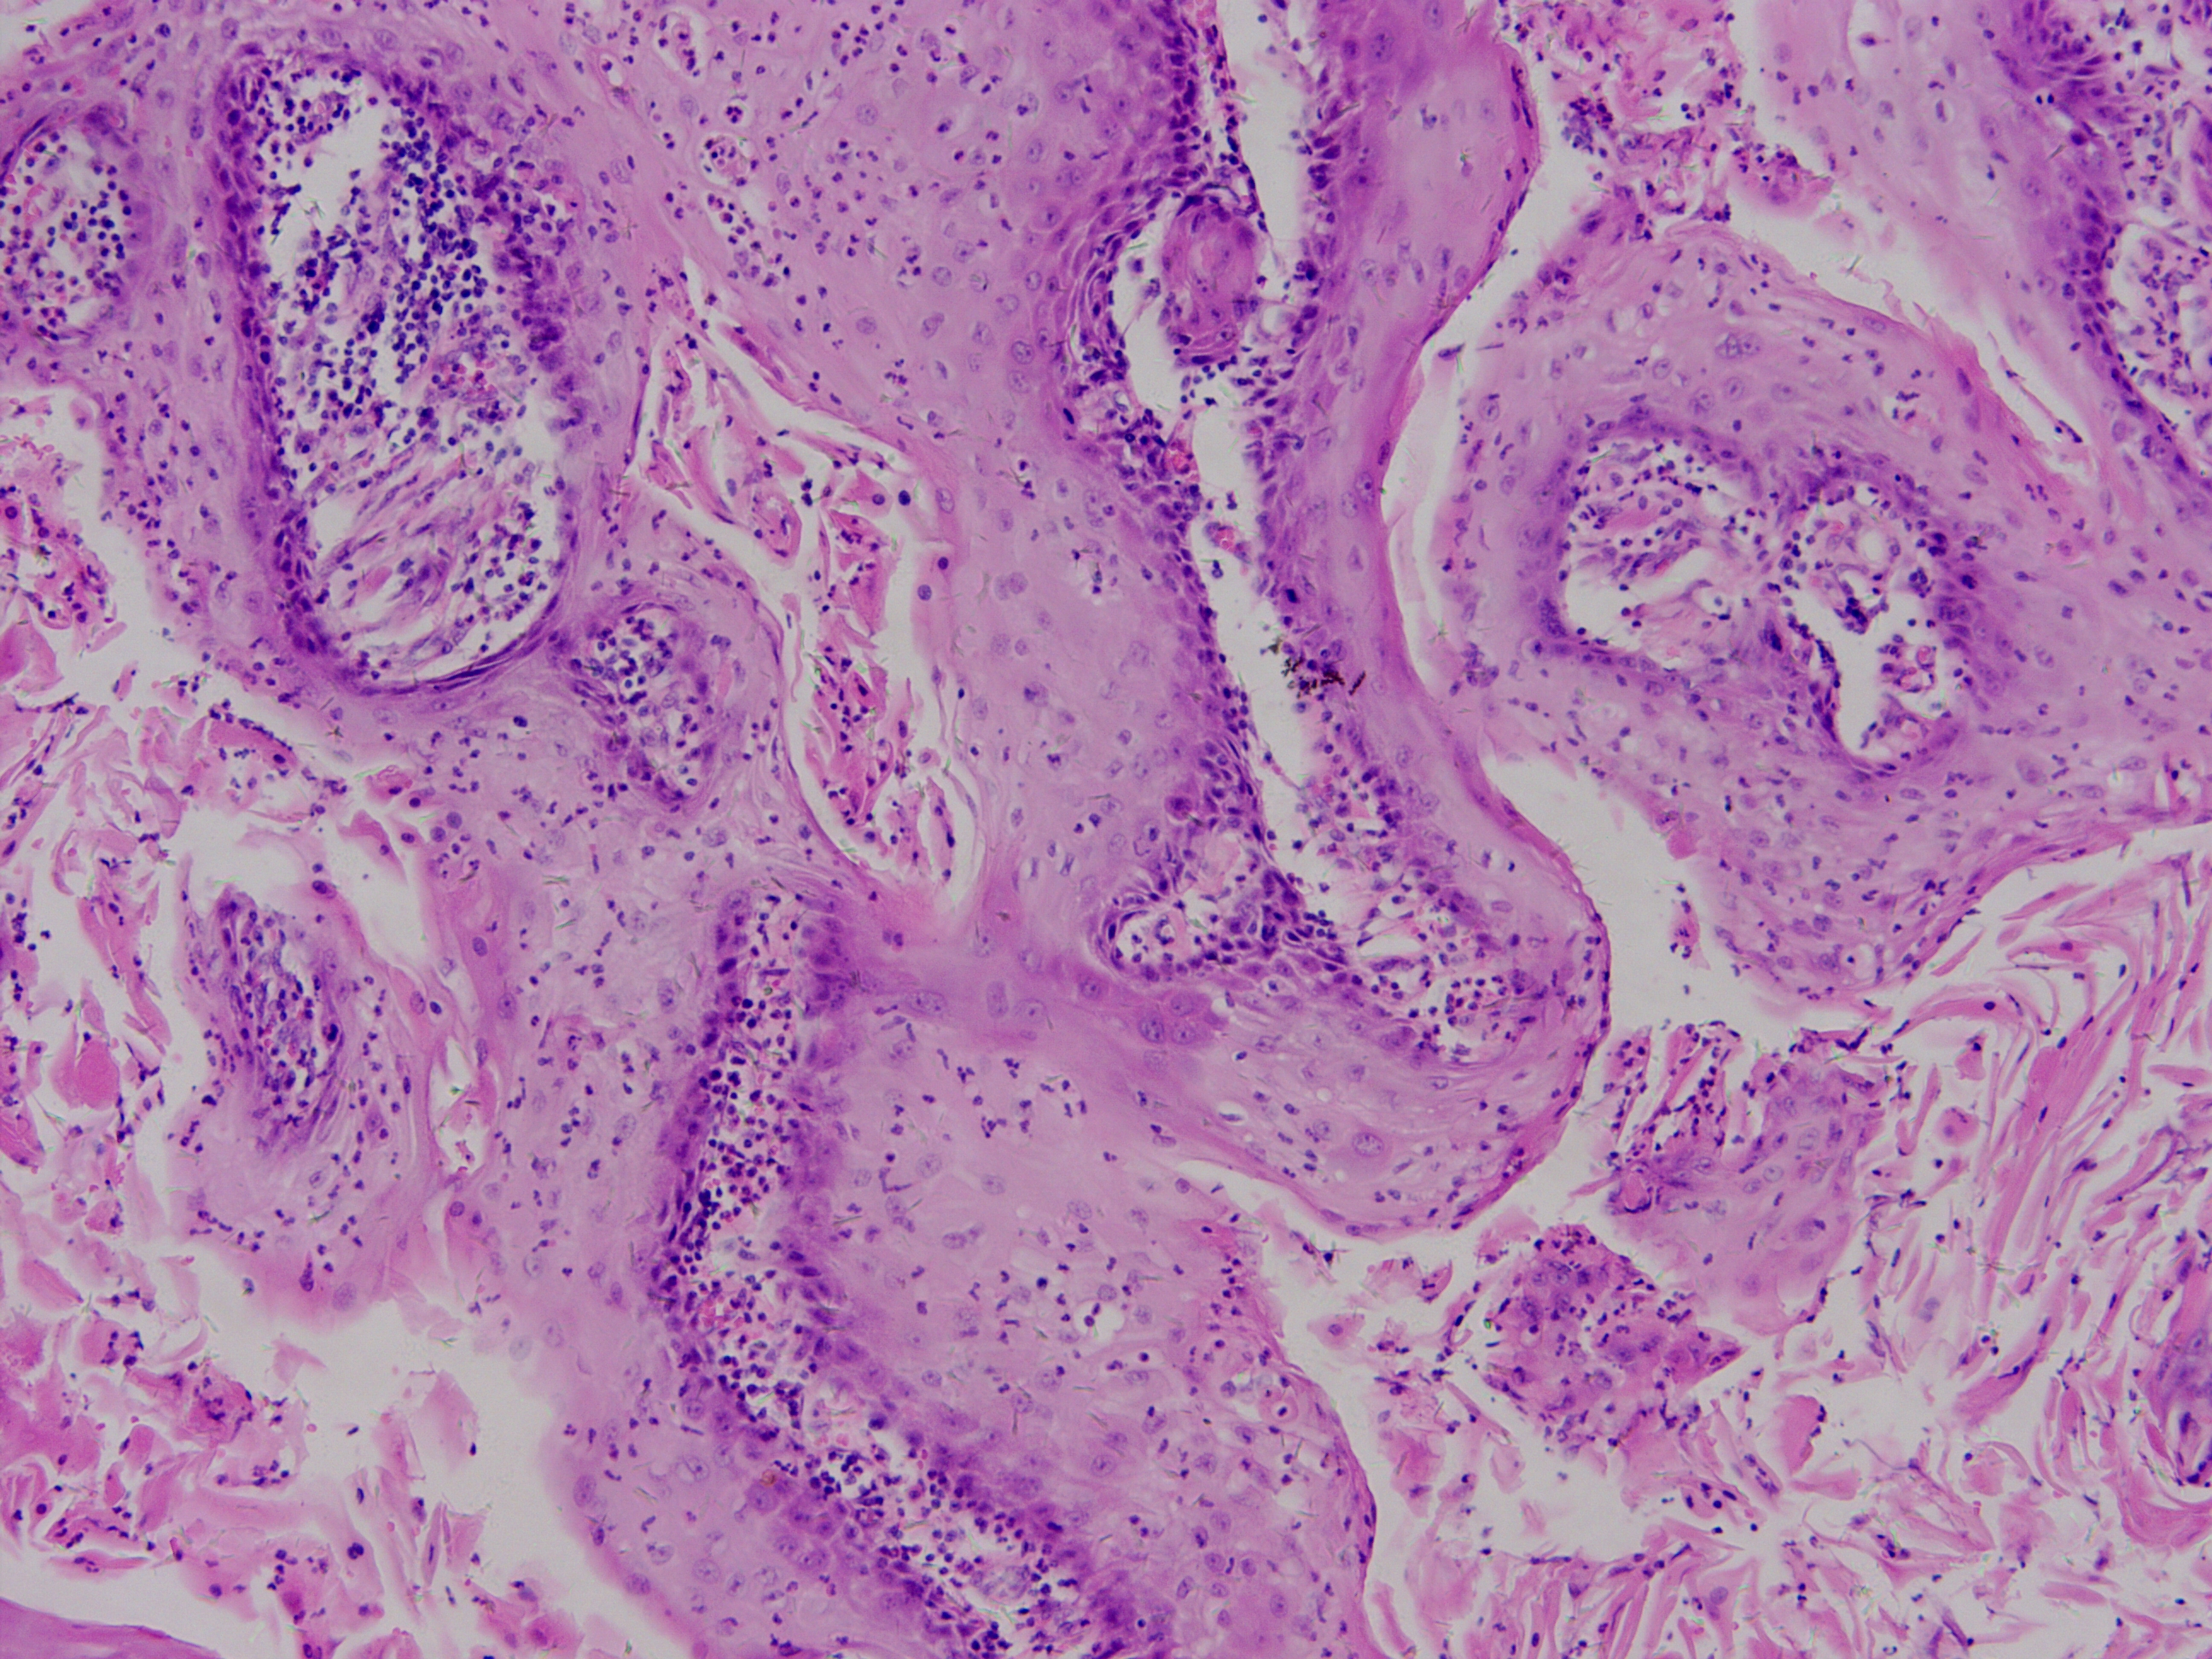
View 1: original magnification x100.
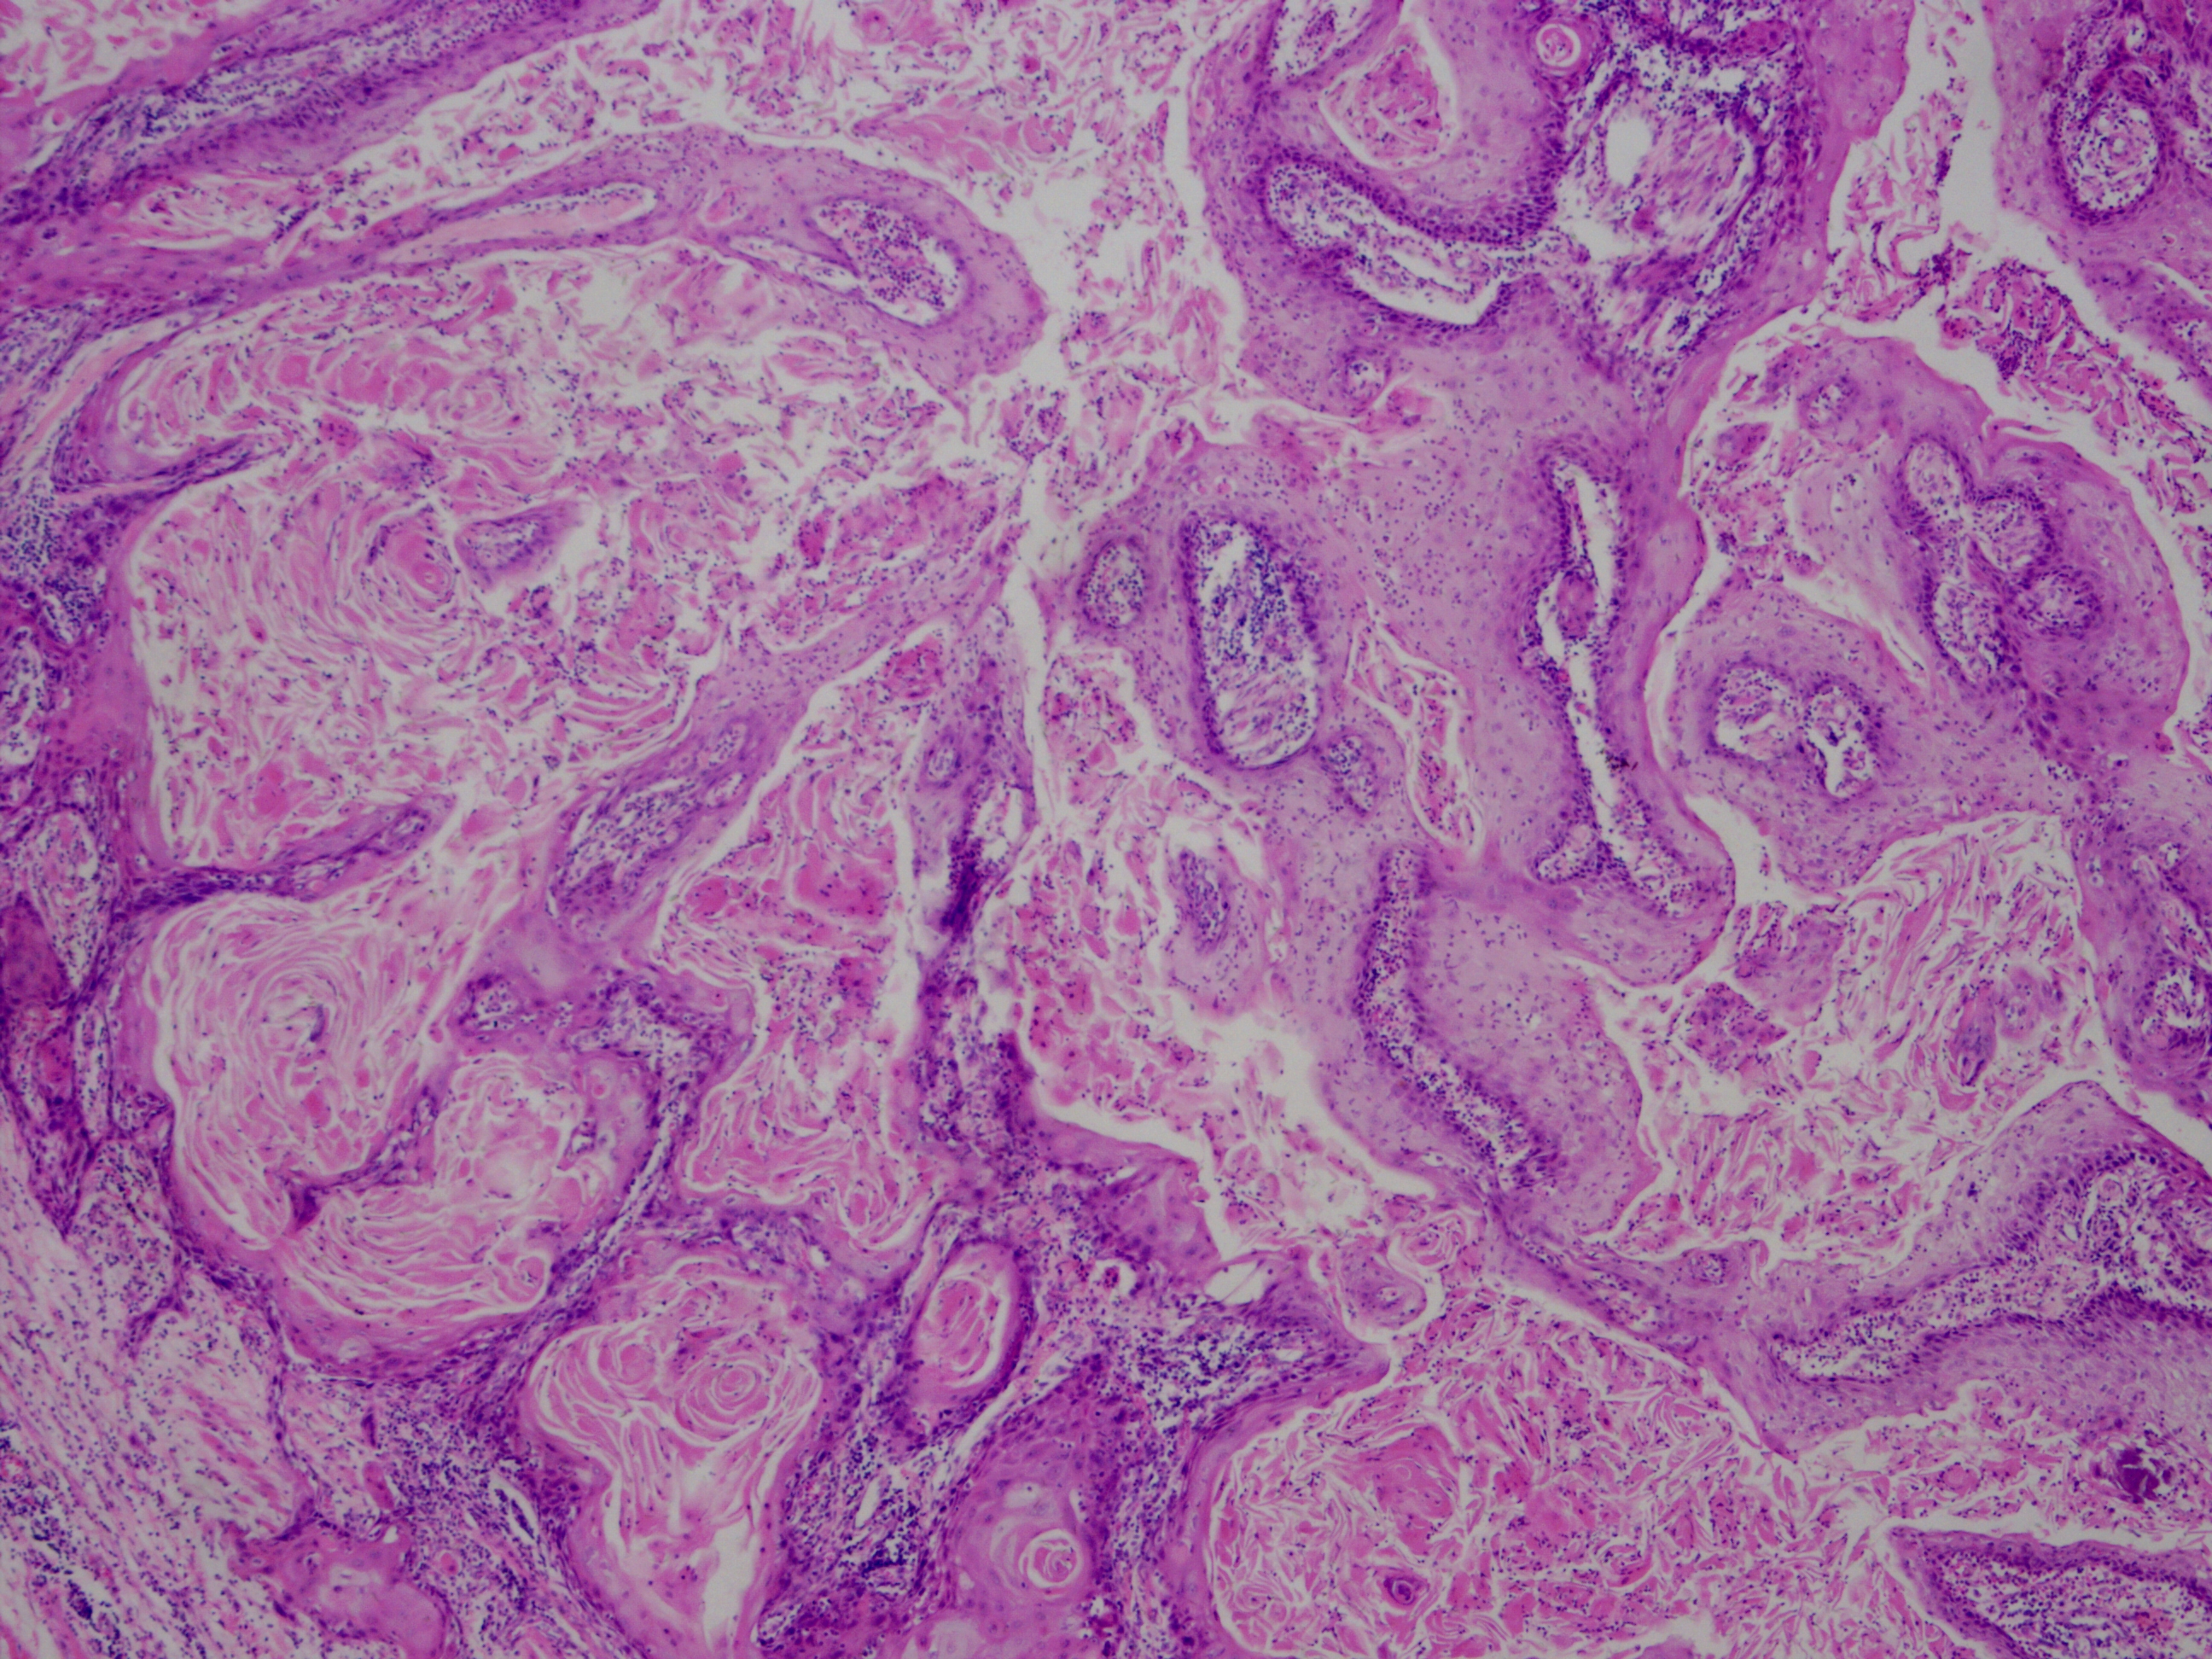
View 2: original magnification x40.
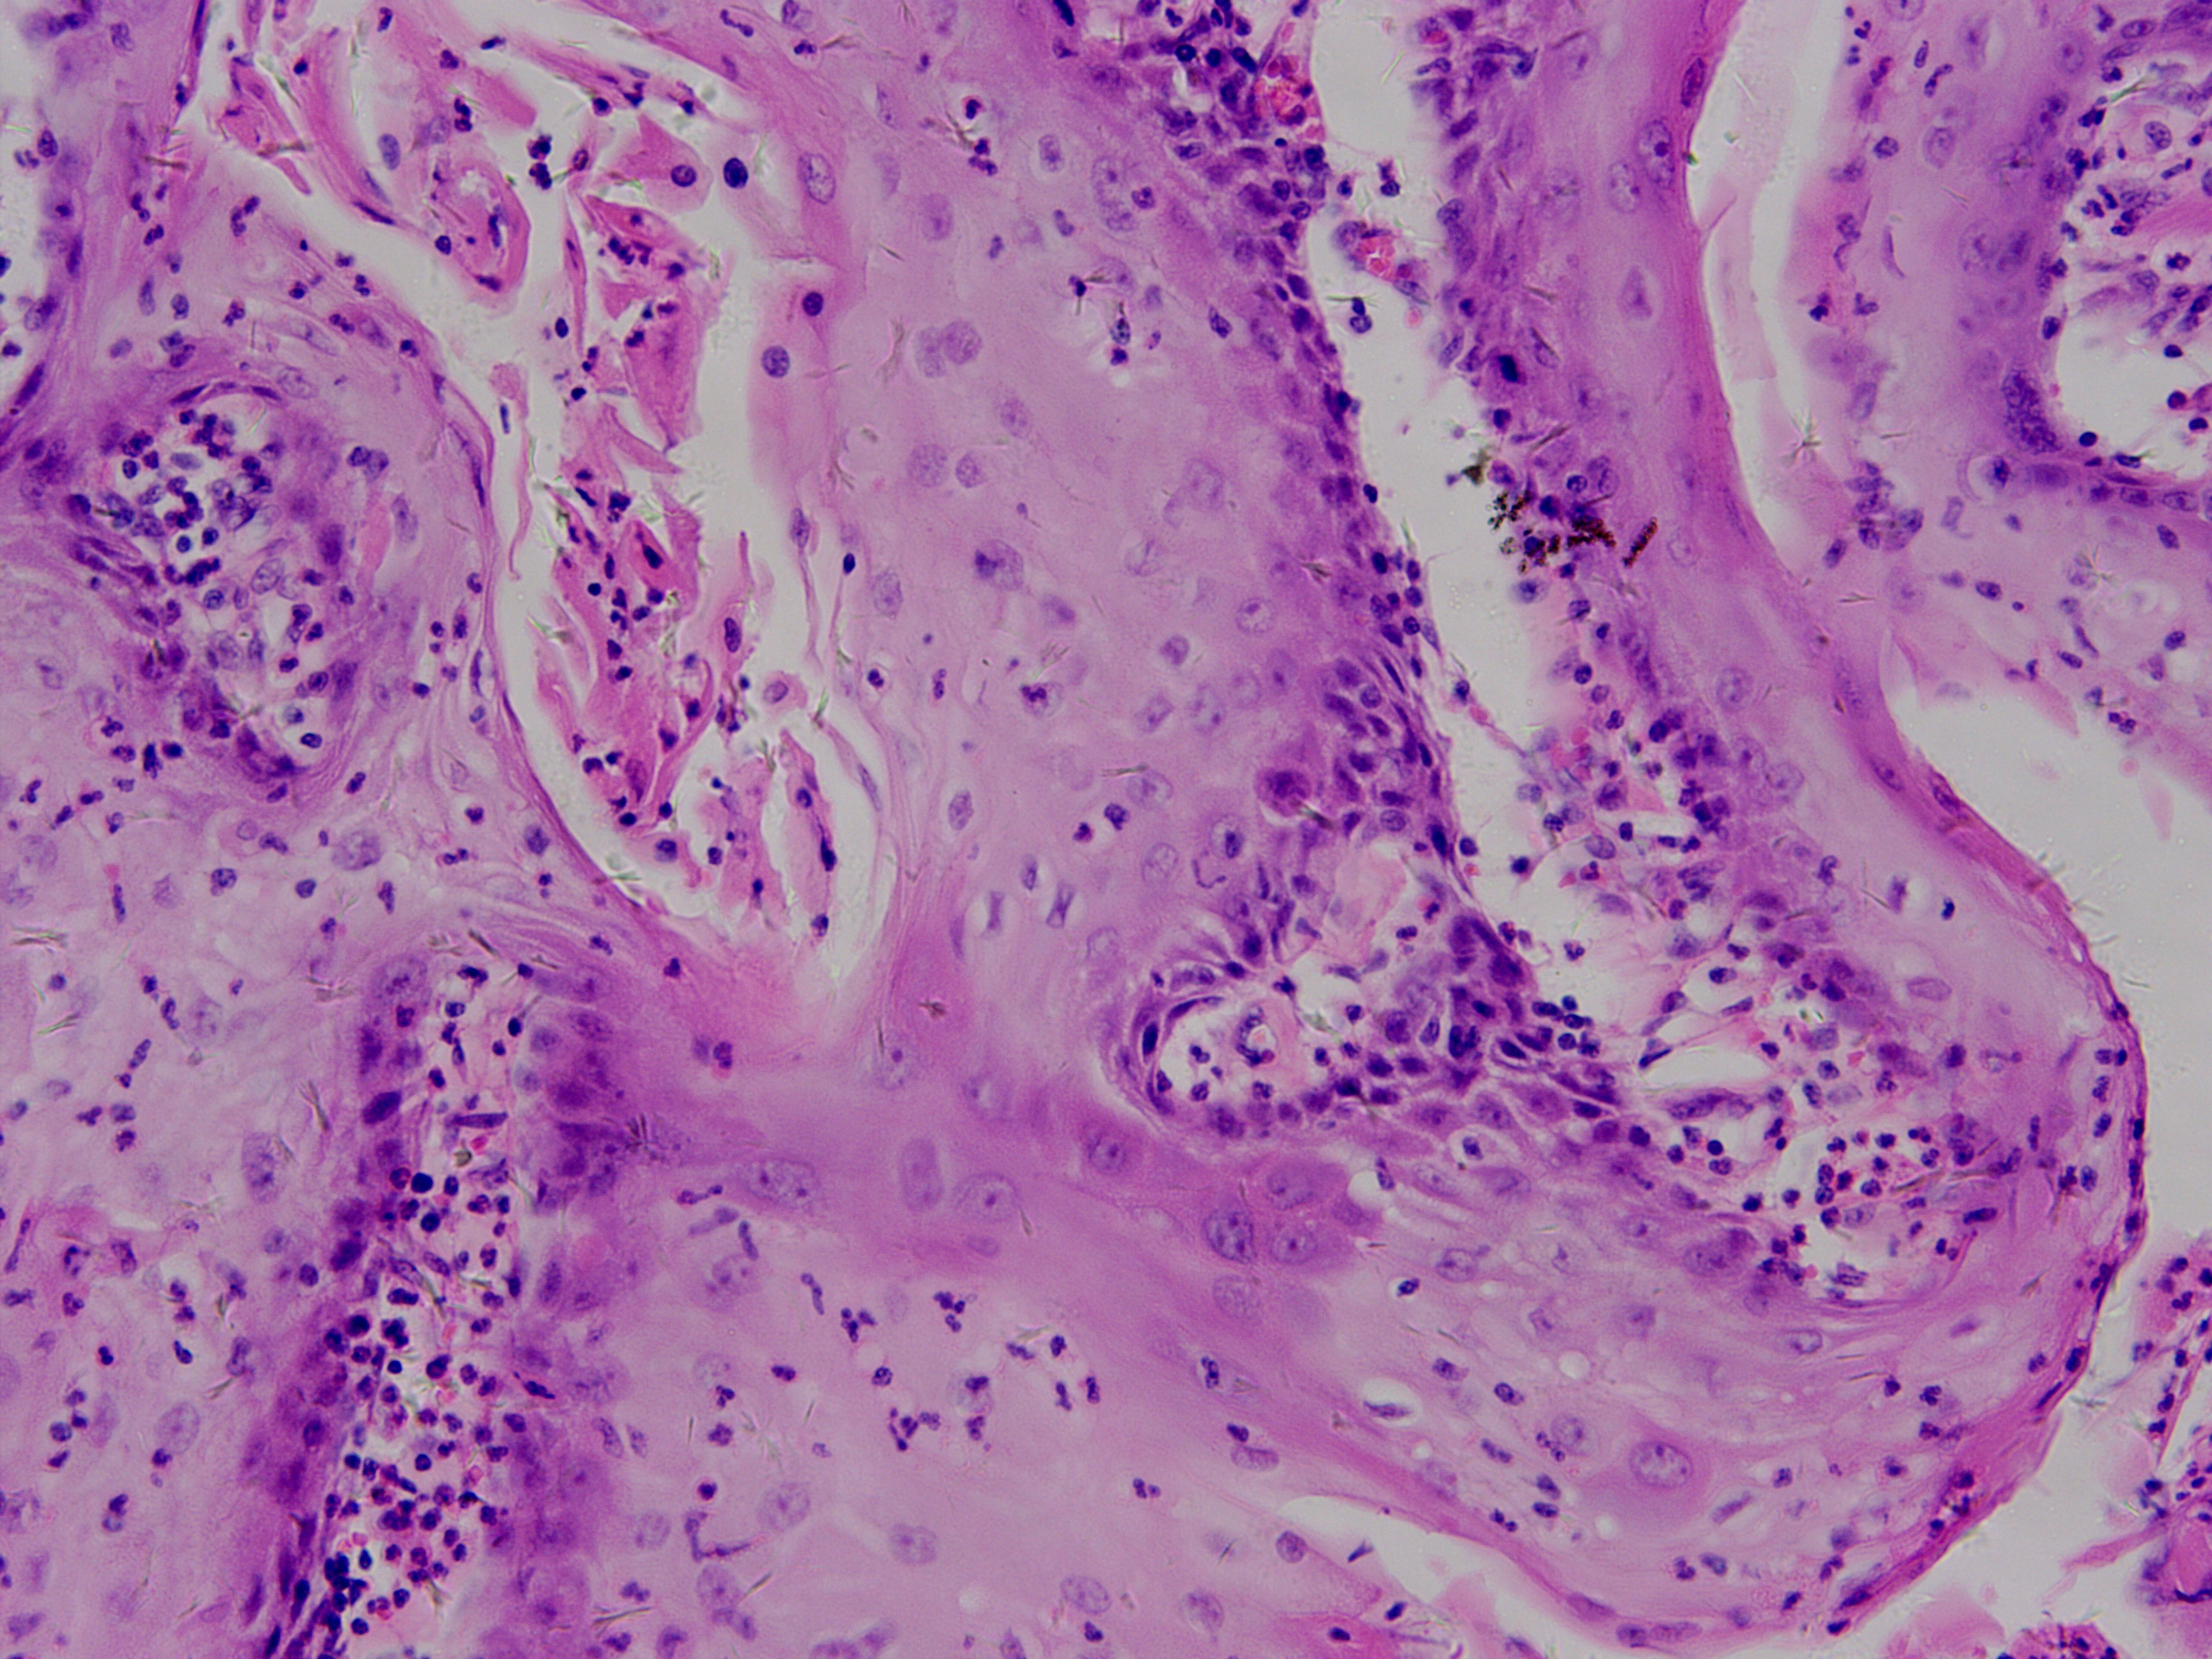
View 3: original magnification x200.
Paraffin section from the buccal mucosa, H&E: three views of one area from the central part of the tumor.
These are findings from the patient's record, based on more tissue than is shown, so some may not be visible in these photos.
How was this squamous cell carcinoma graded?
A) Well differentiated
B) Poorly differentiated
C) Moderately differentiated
Well differentiated (option A).
The record notes regional lymph node metastasis. The record does not list perineural invasion or vascular invasion. The record gives the resection margin as clear of tumor.